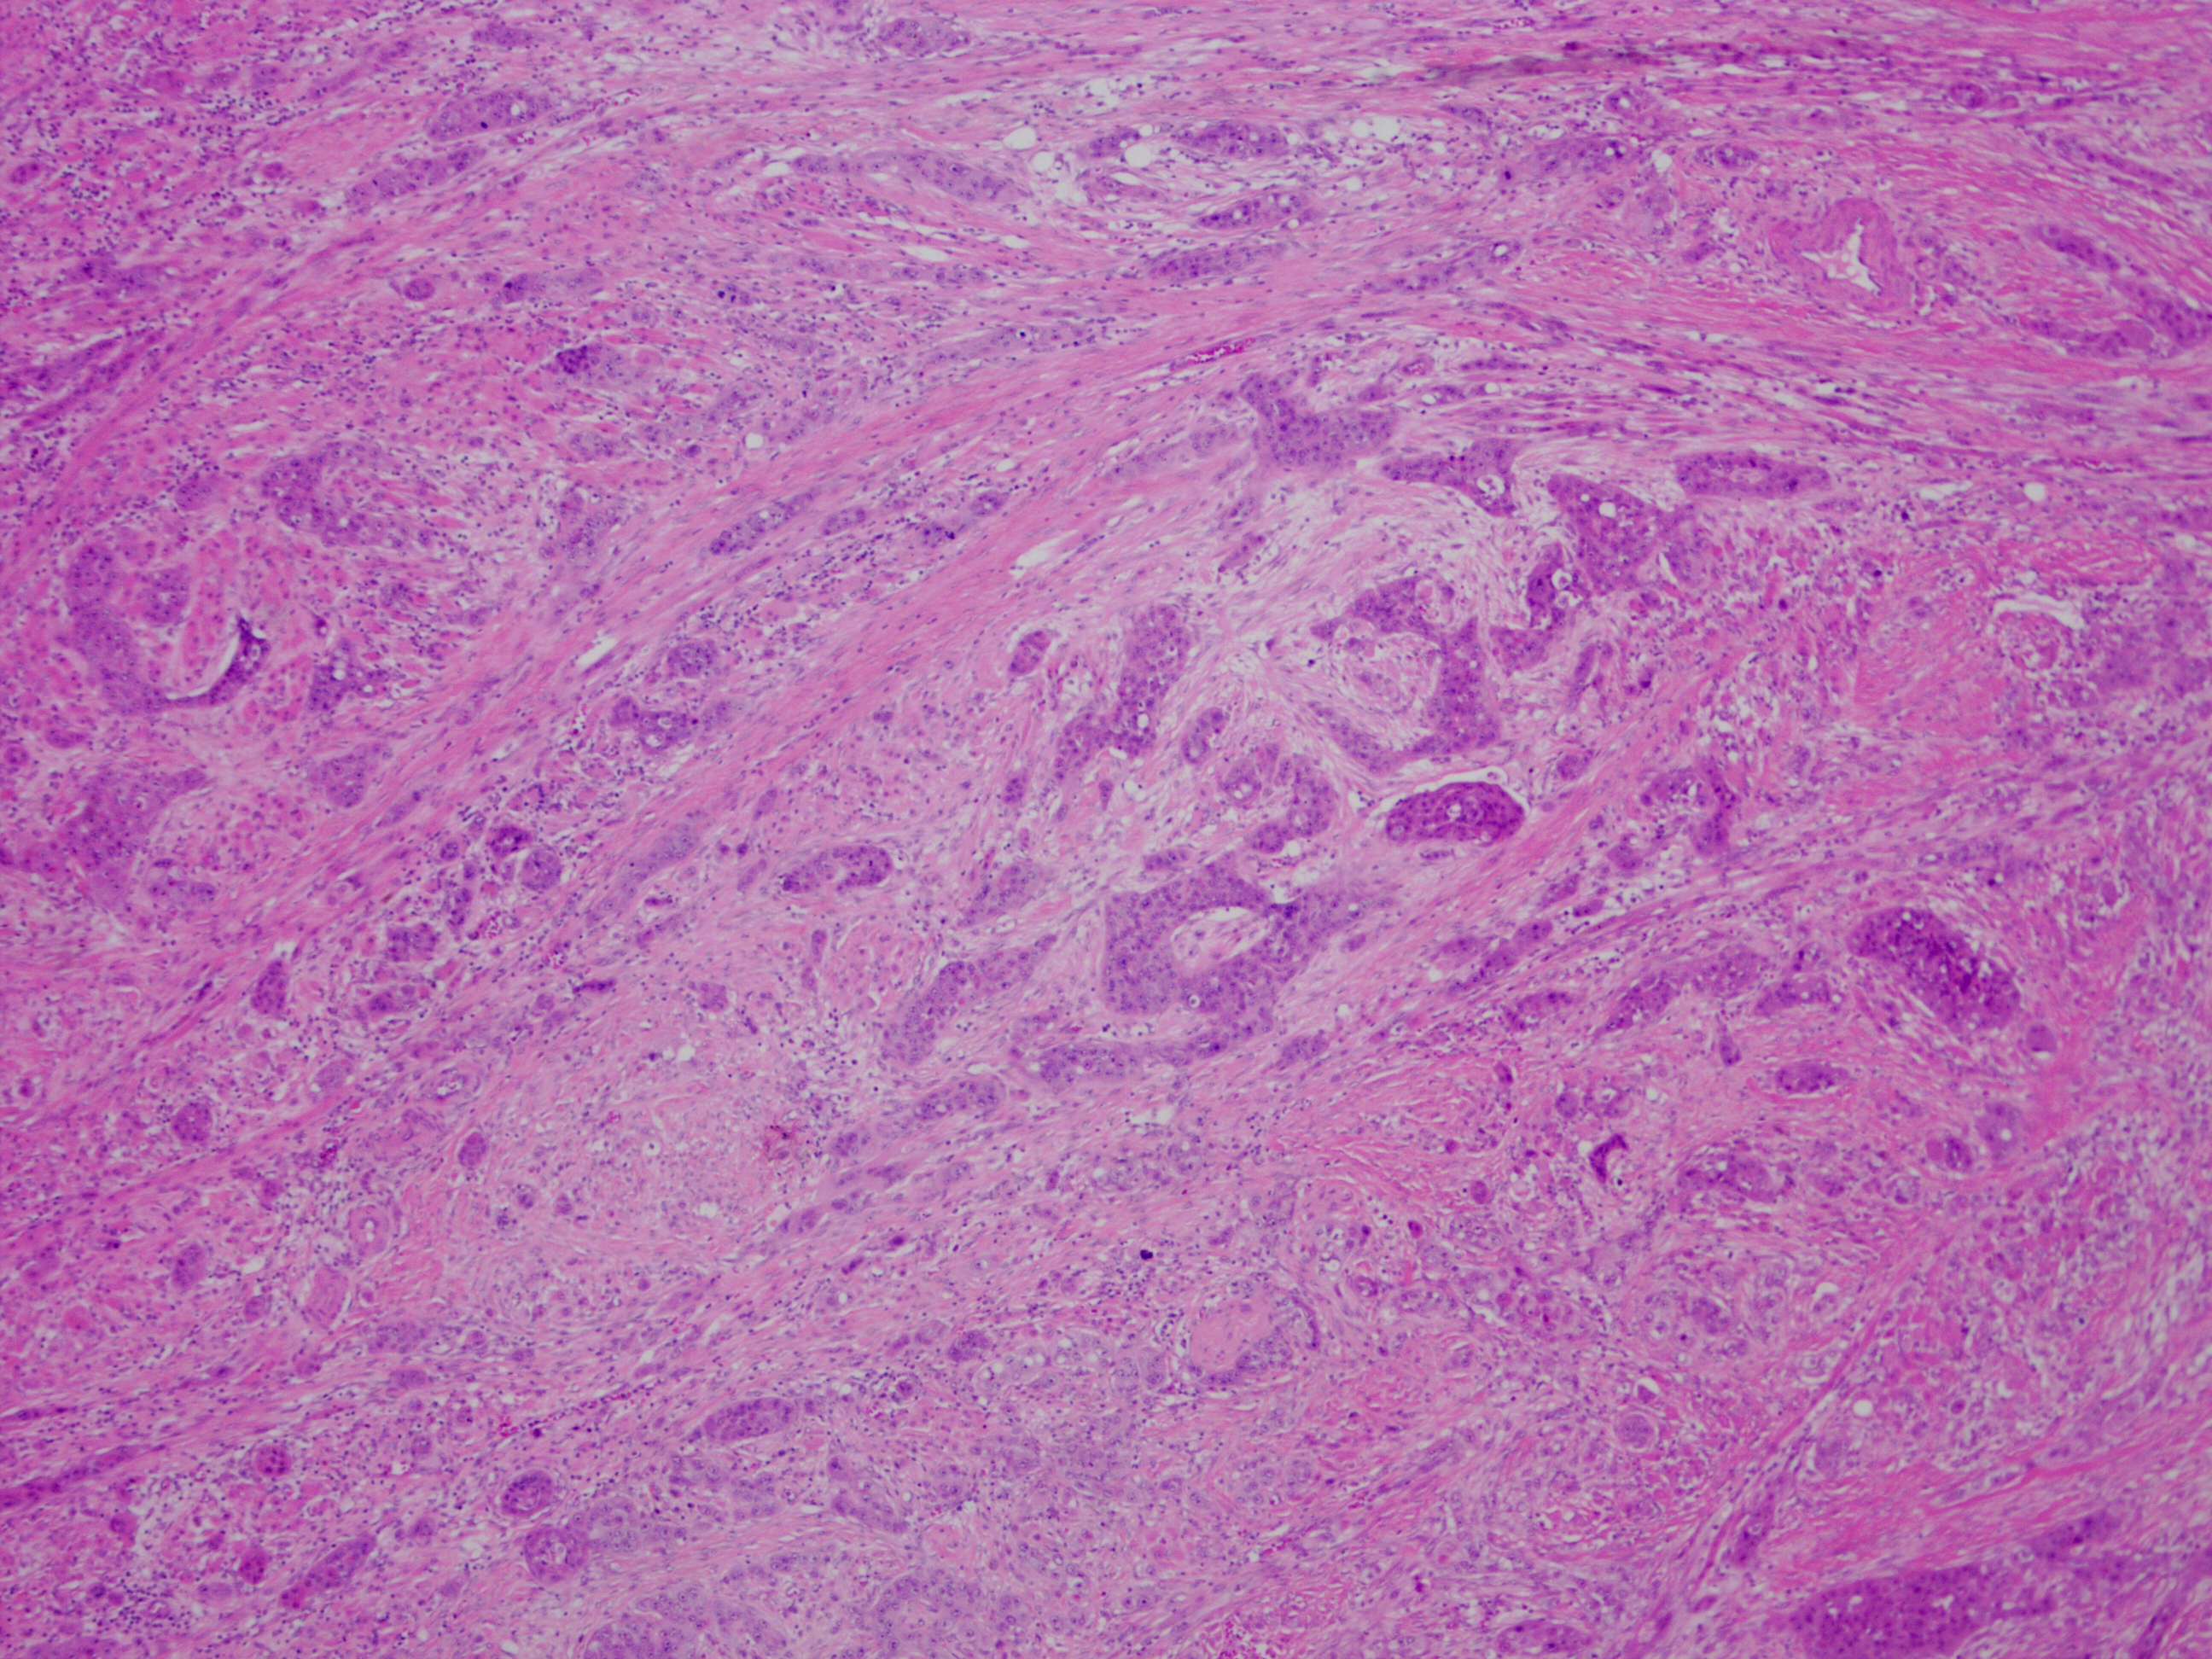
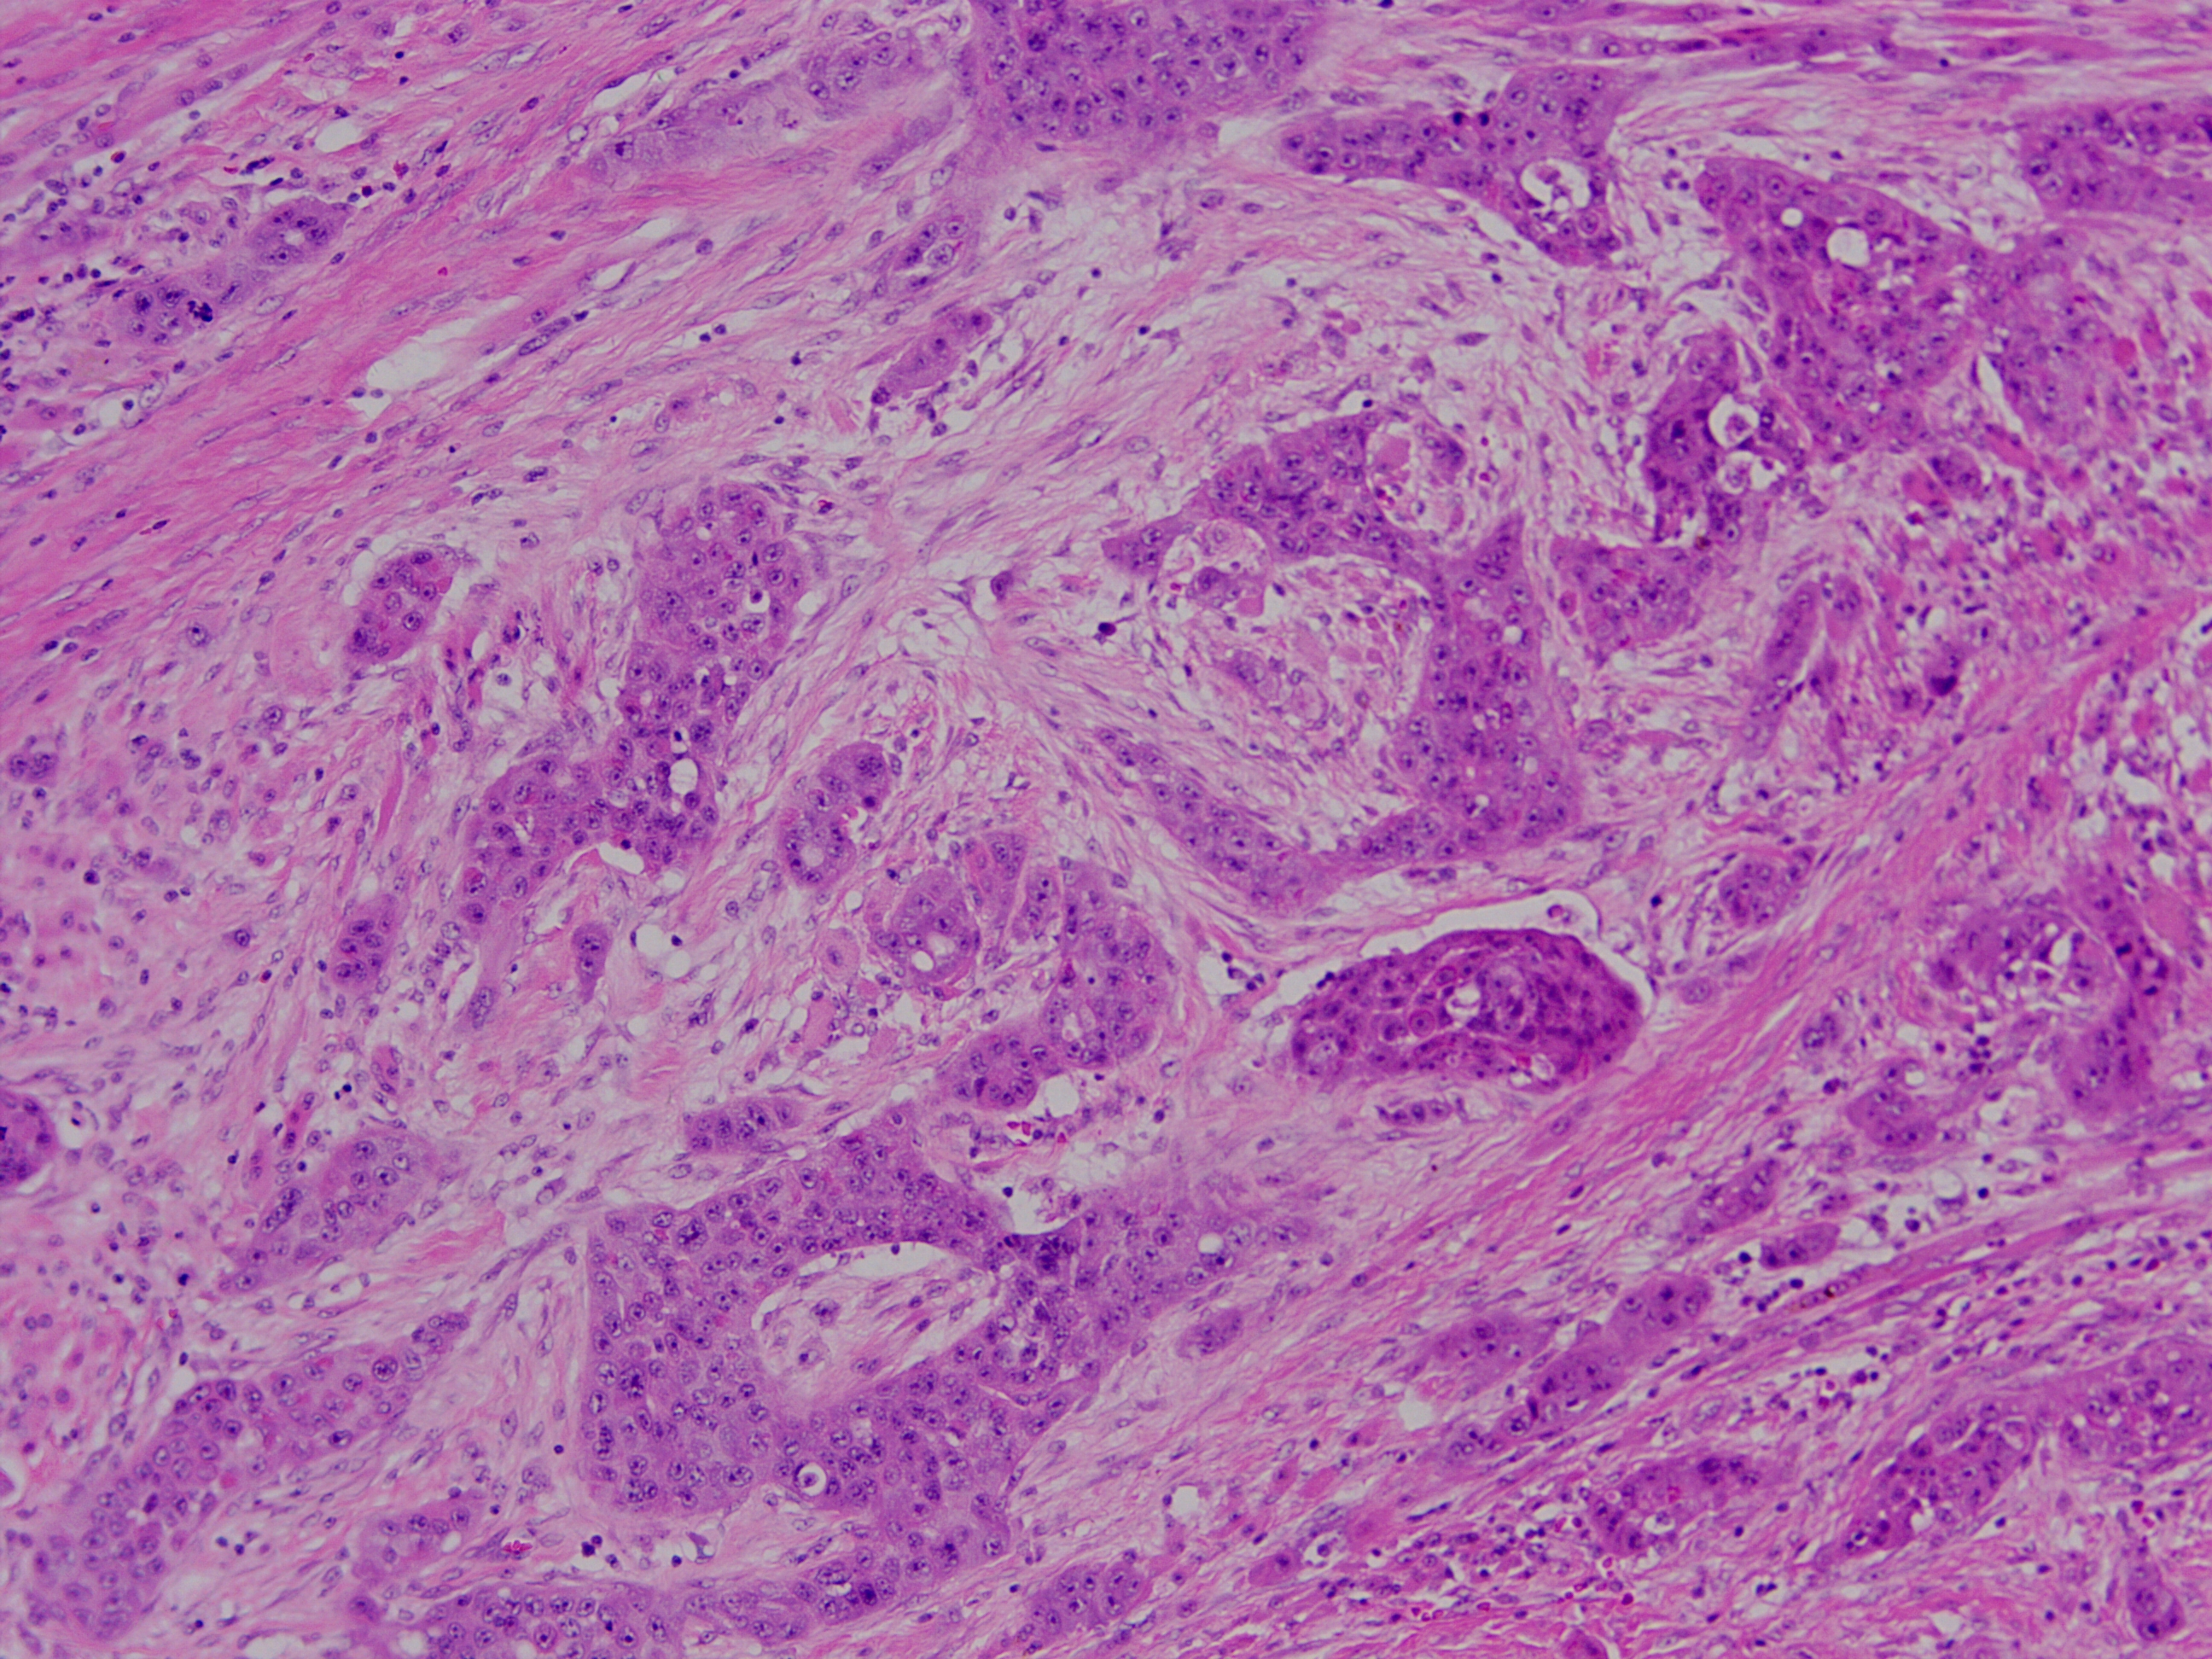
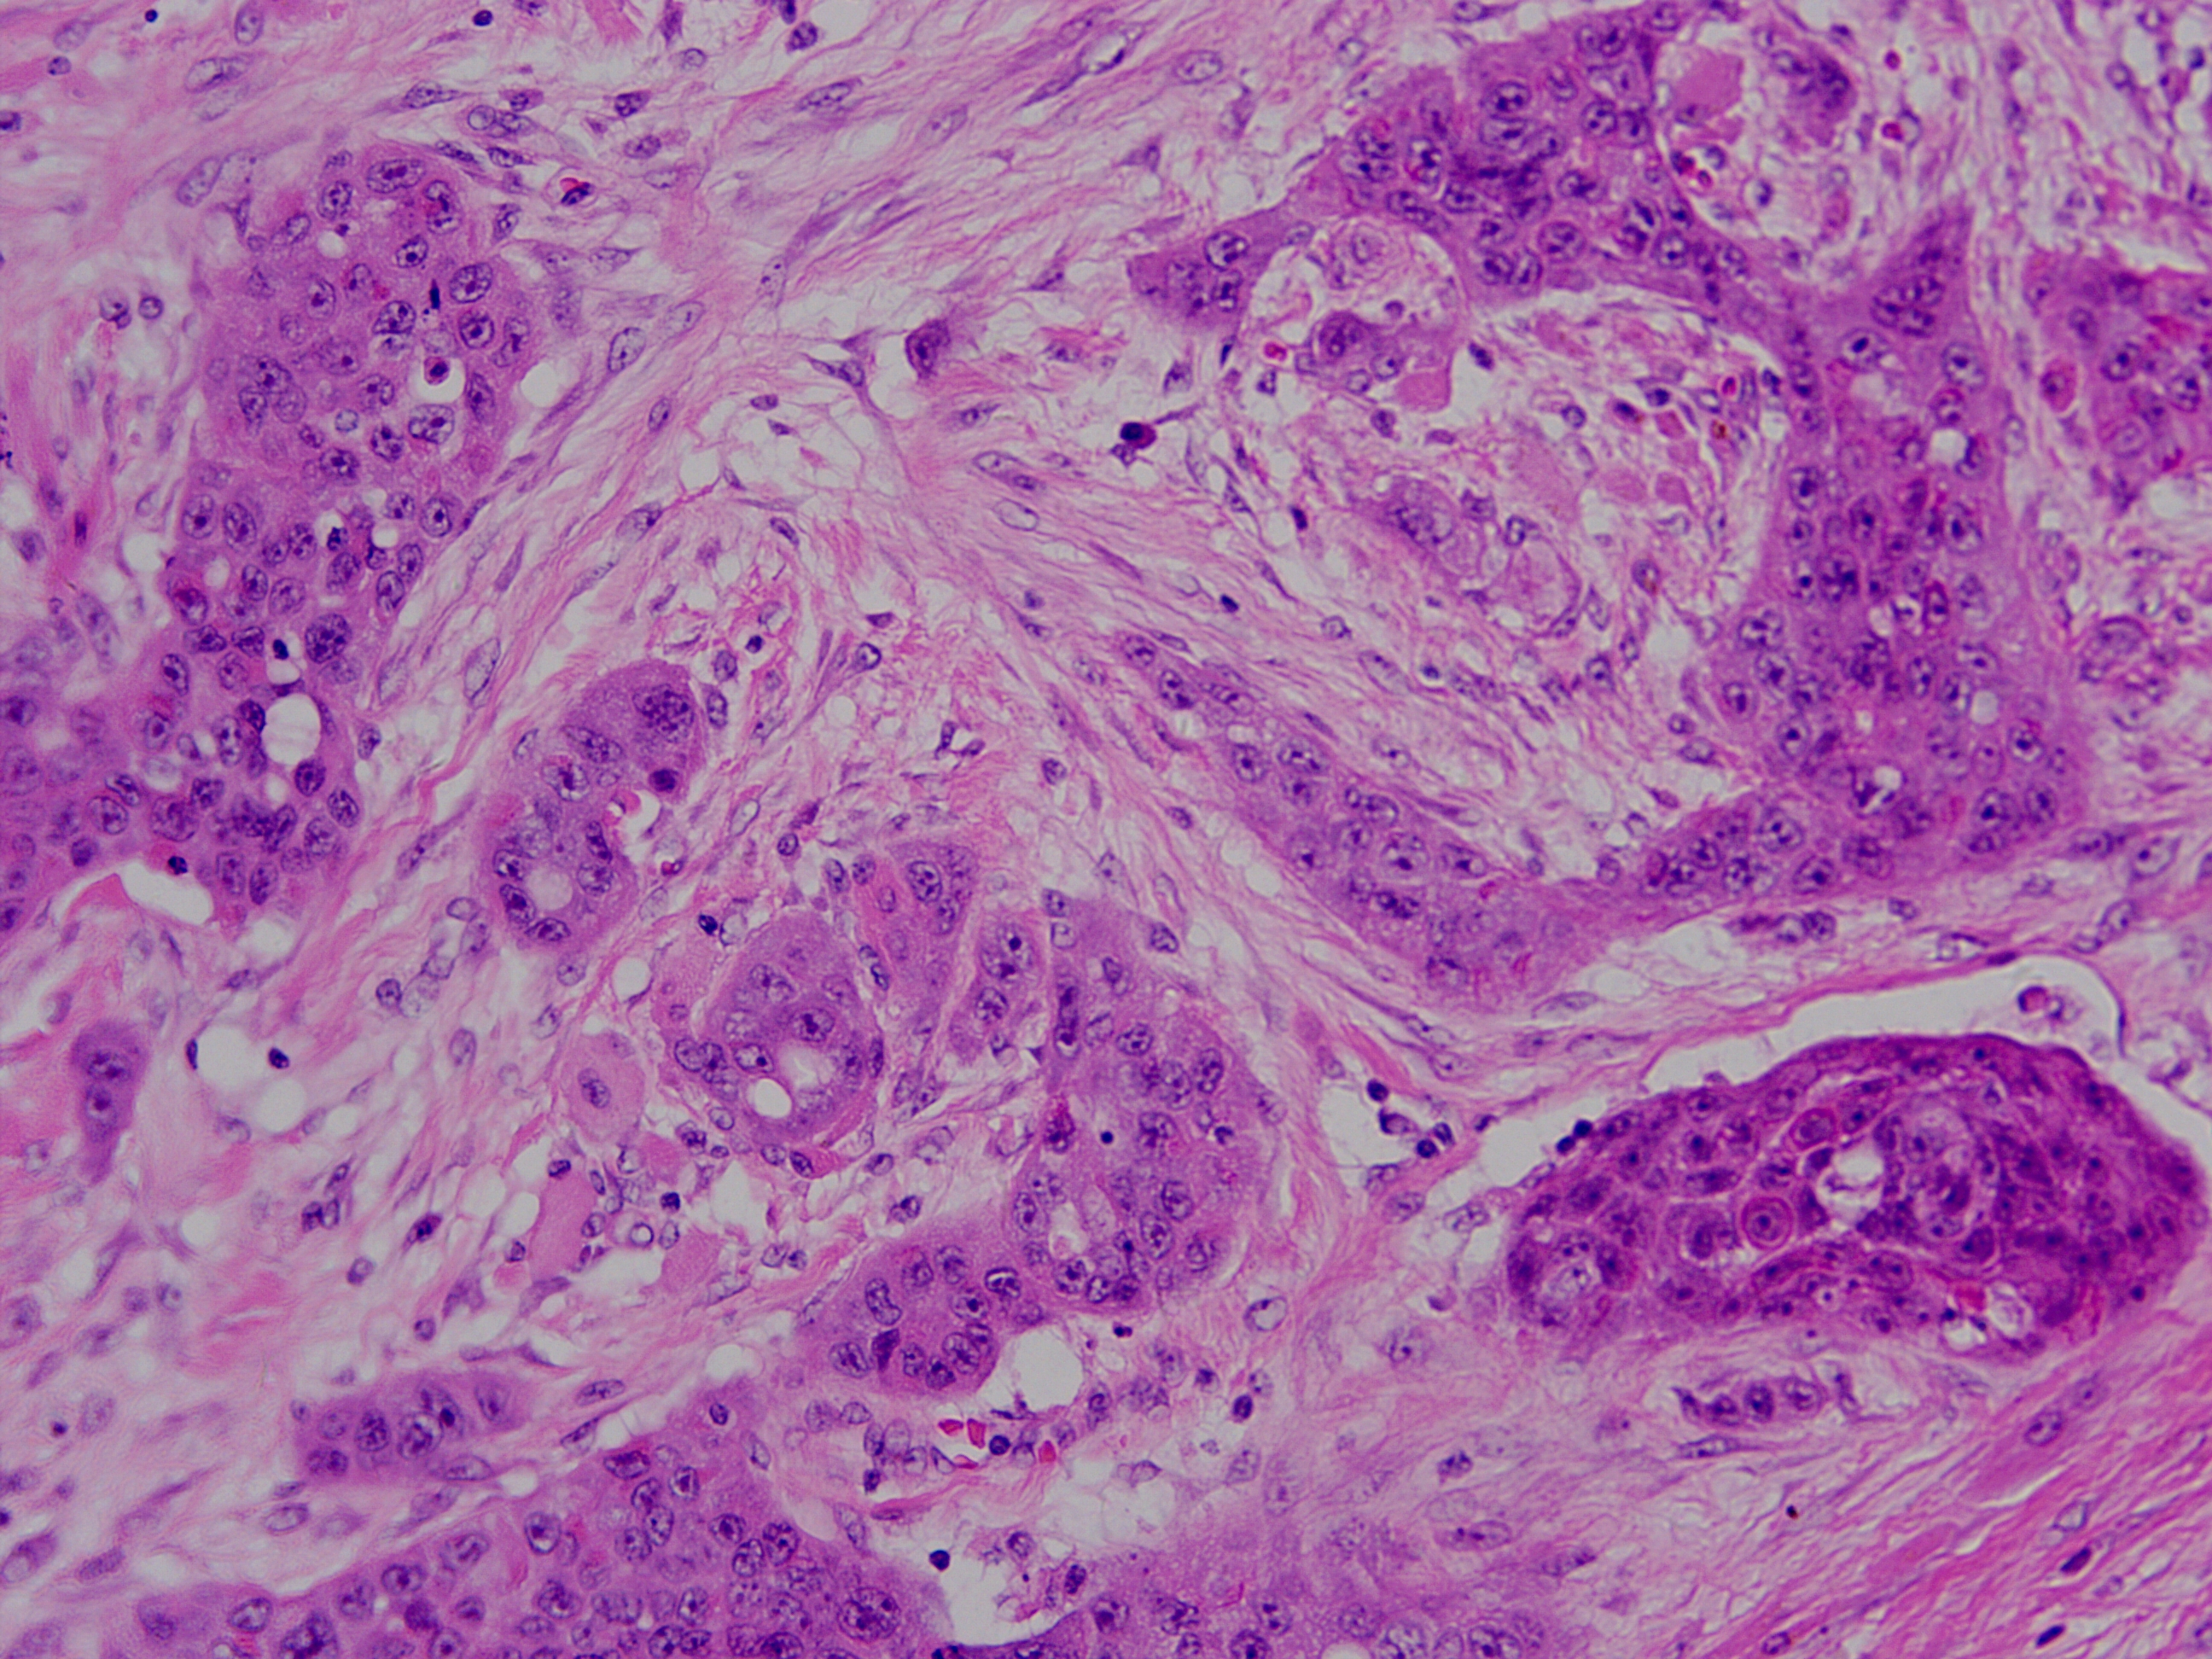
Three views of one area at ×40, ×100 and ×200, in that order: a lesion removed from the tongue, stained with H&E, showing the core of the tumor.
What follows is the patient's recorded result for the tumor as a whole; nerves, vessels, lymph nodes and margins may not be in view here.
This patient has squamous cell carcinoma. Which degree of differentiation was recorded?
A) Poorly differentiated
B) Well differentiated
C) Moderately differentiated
Moderately differentiated (option C).
The record also documents vascular invasion and metastasis to head and neck lymph nodes. There is no record of perineural invasion (PNI). The resection margin was recorded as negative.